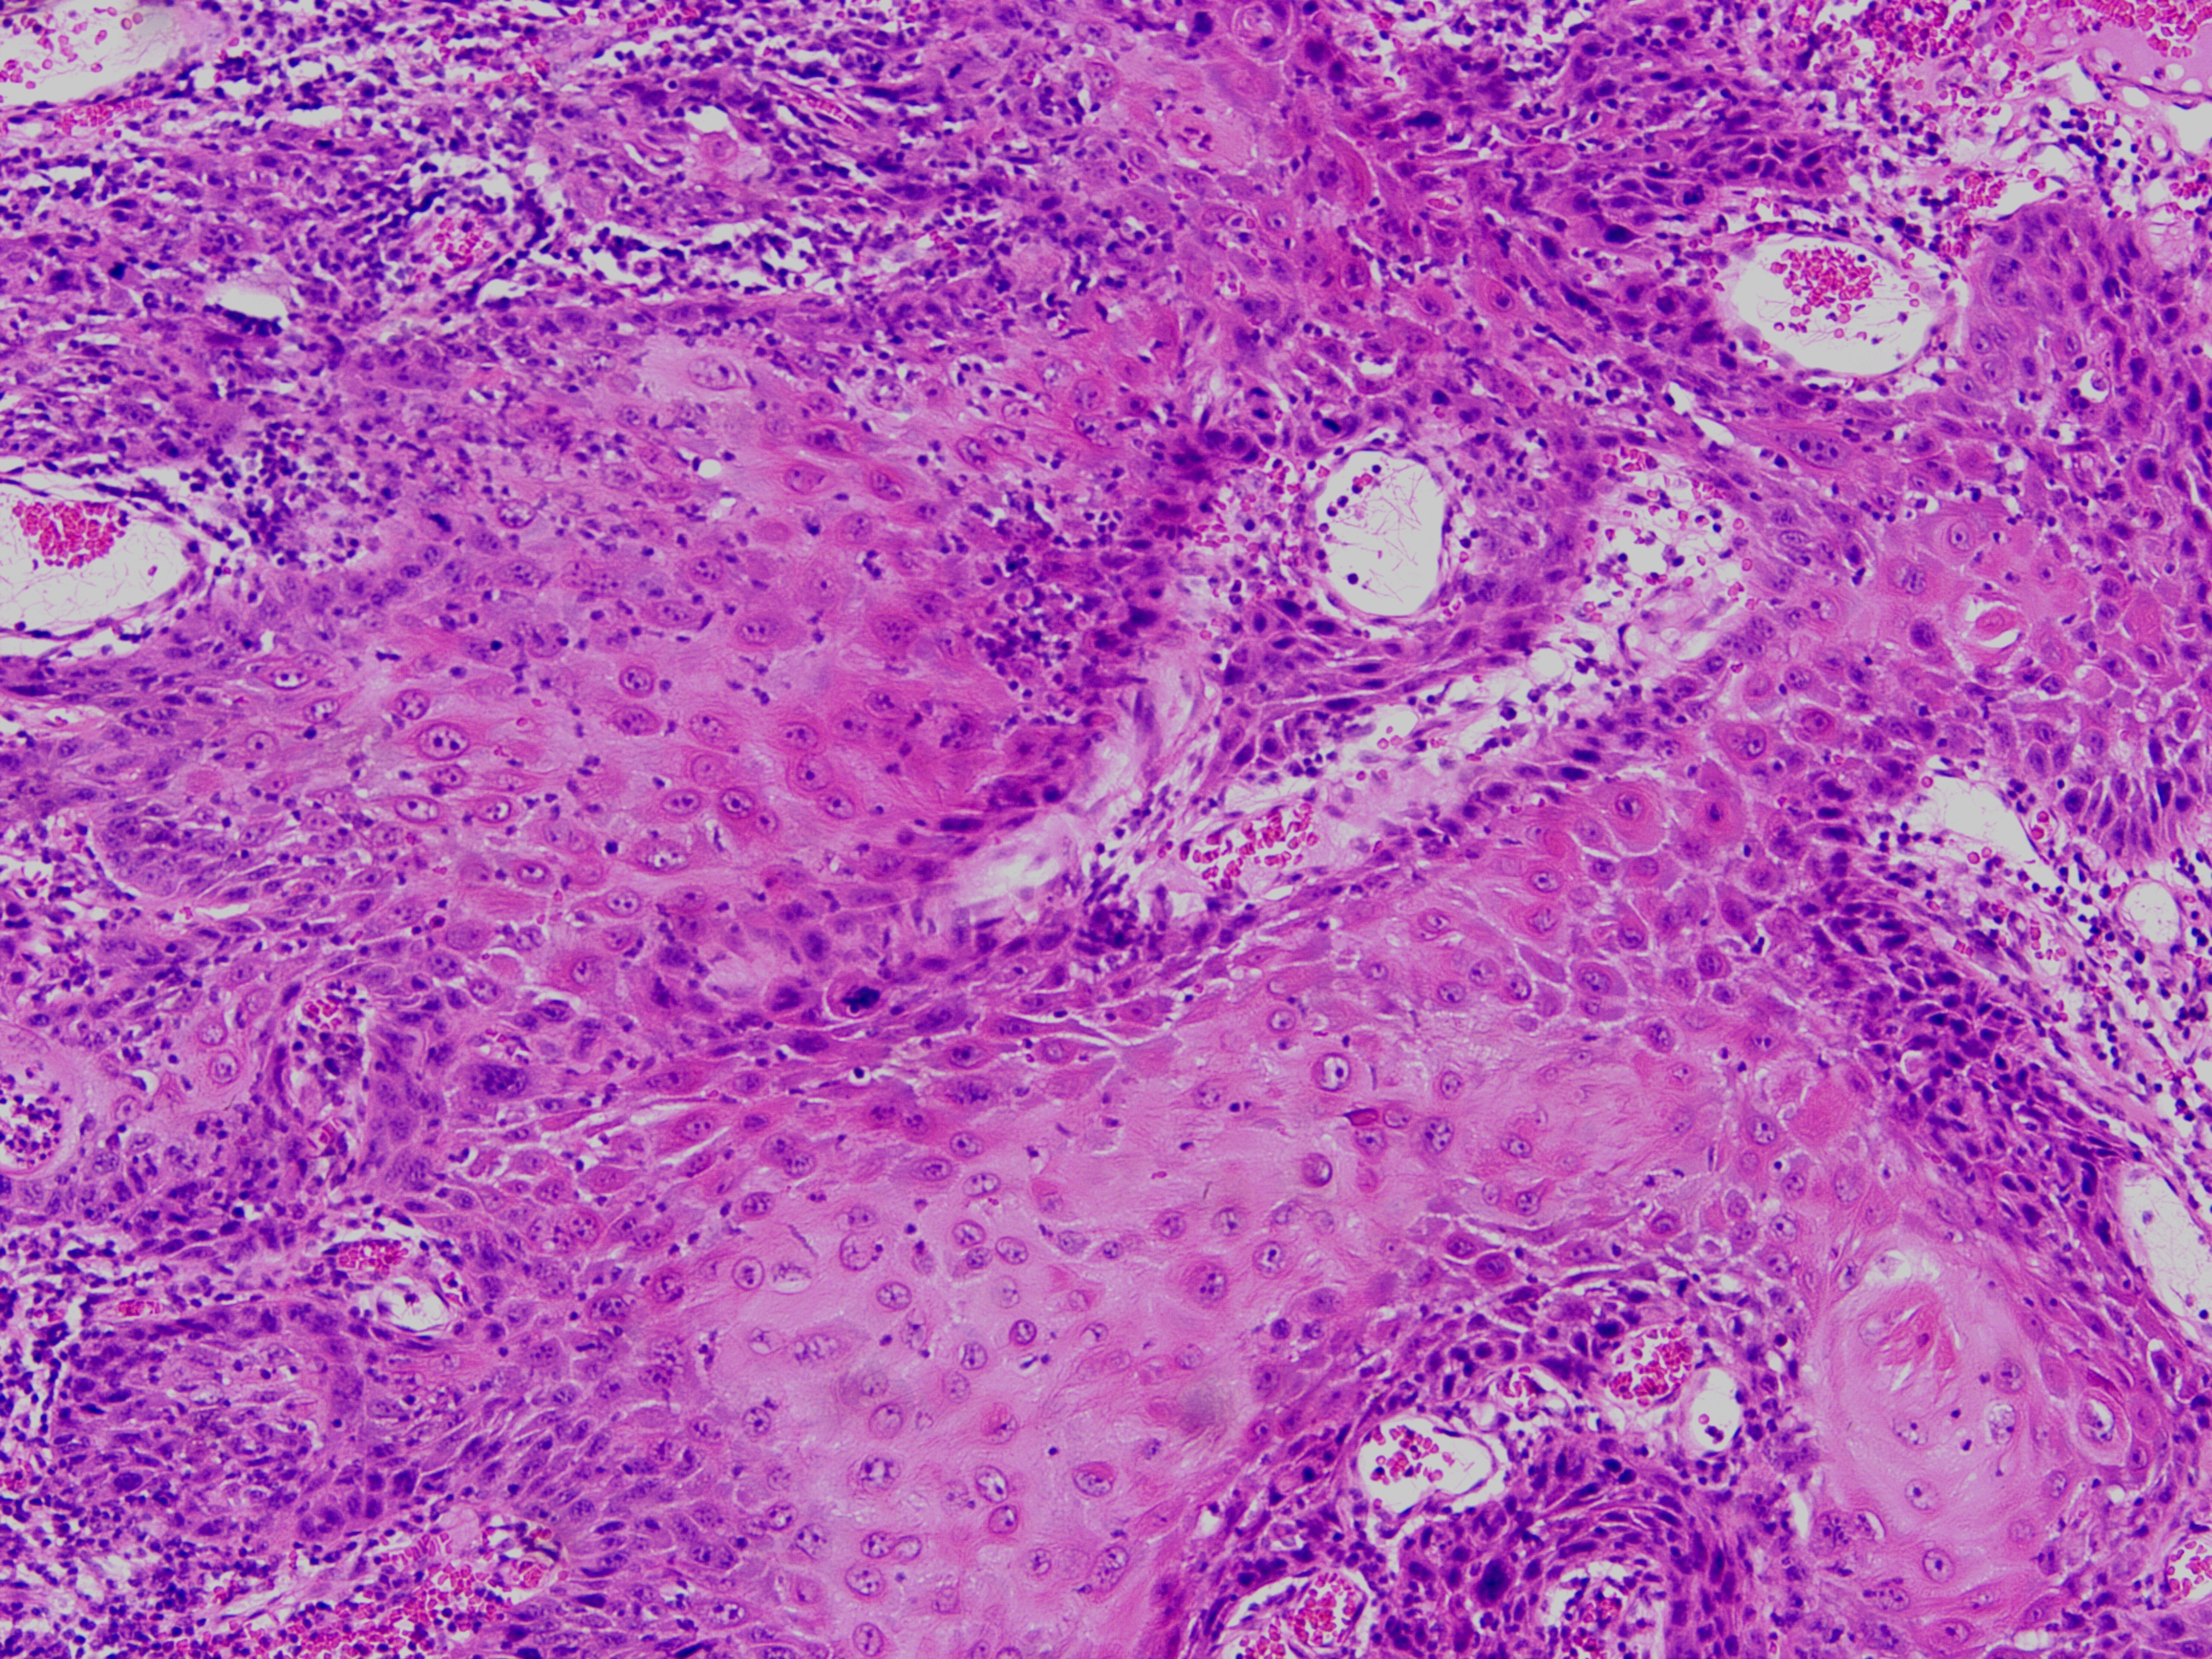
Image 1: H&E stain, 10x objective.
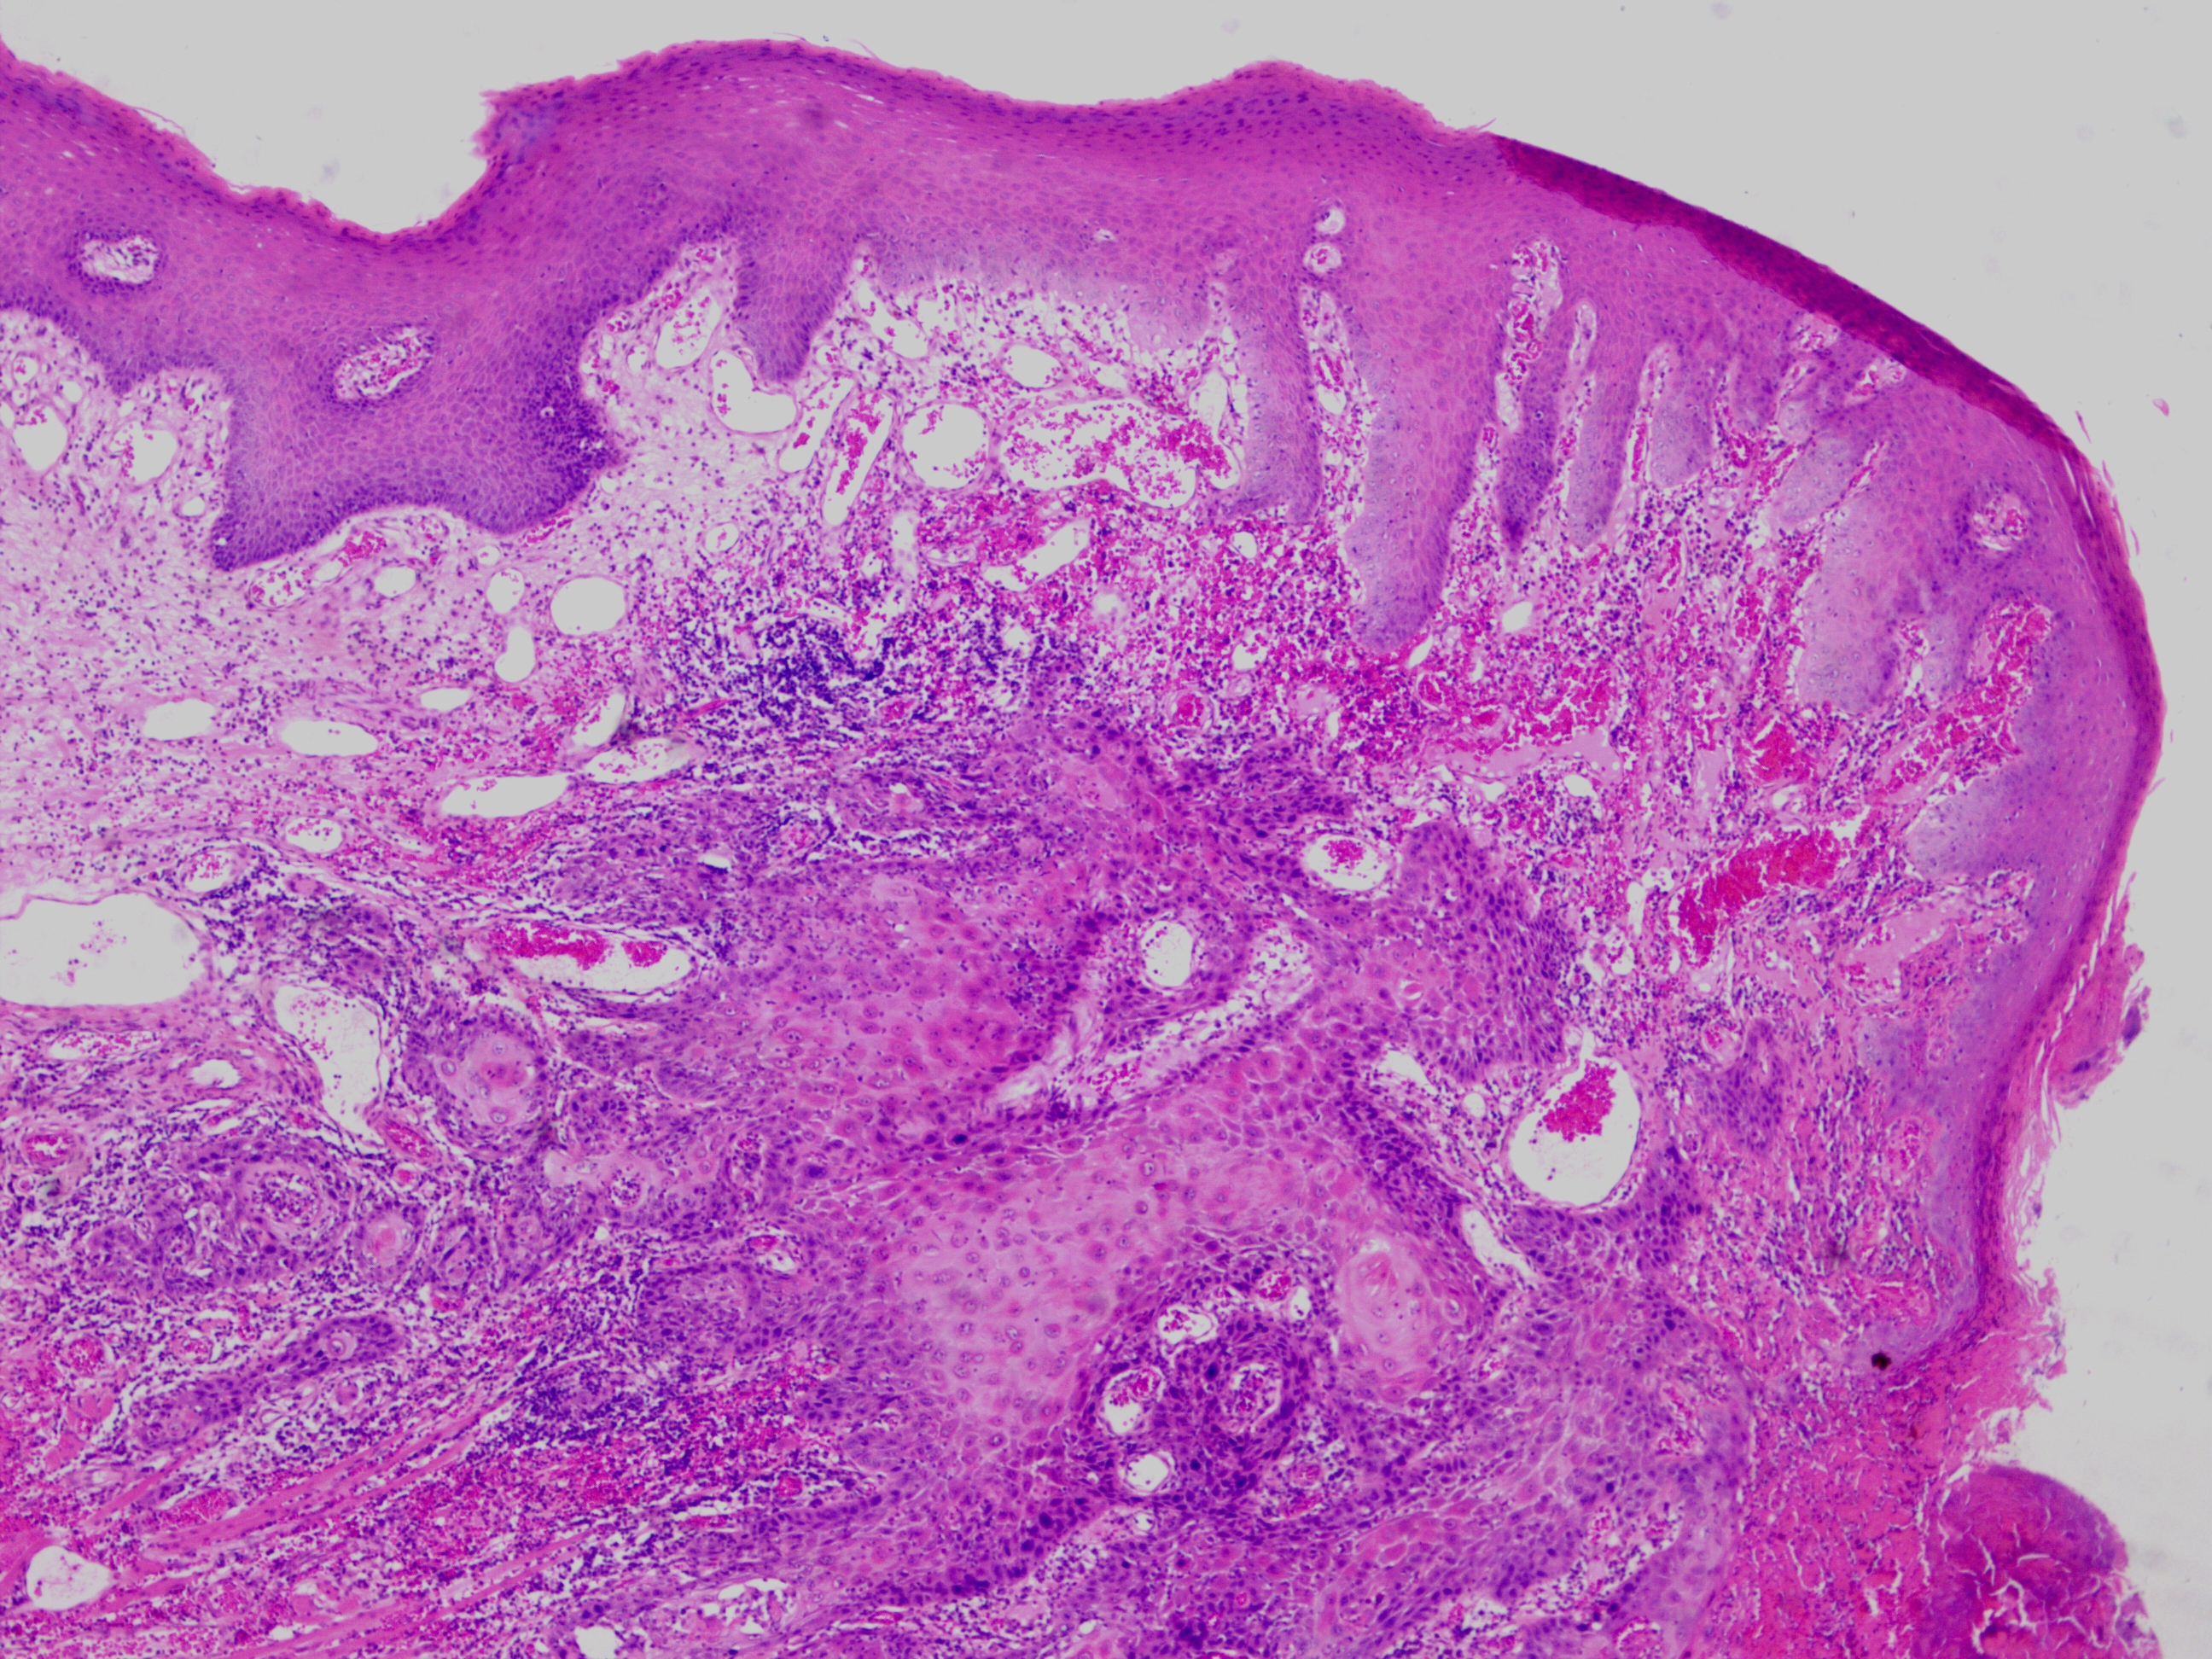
Image 2: H&E stain, 4x objective.
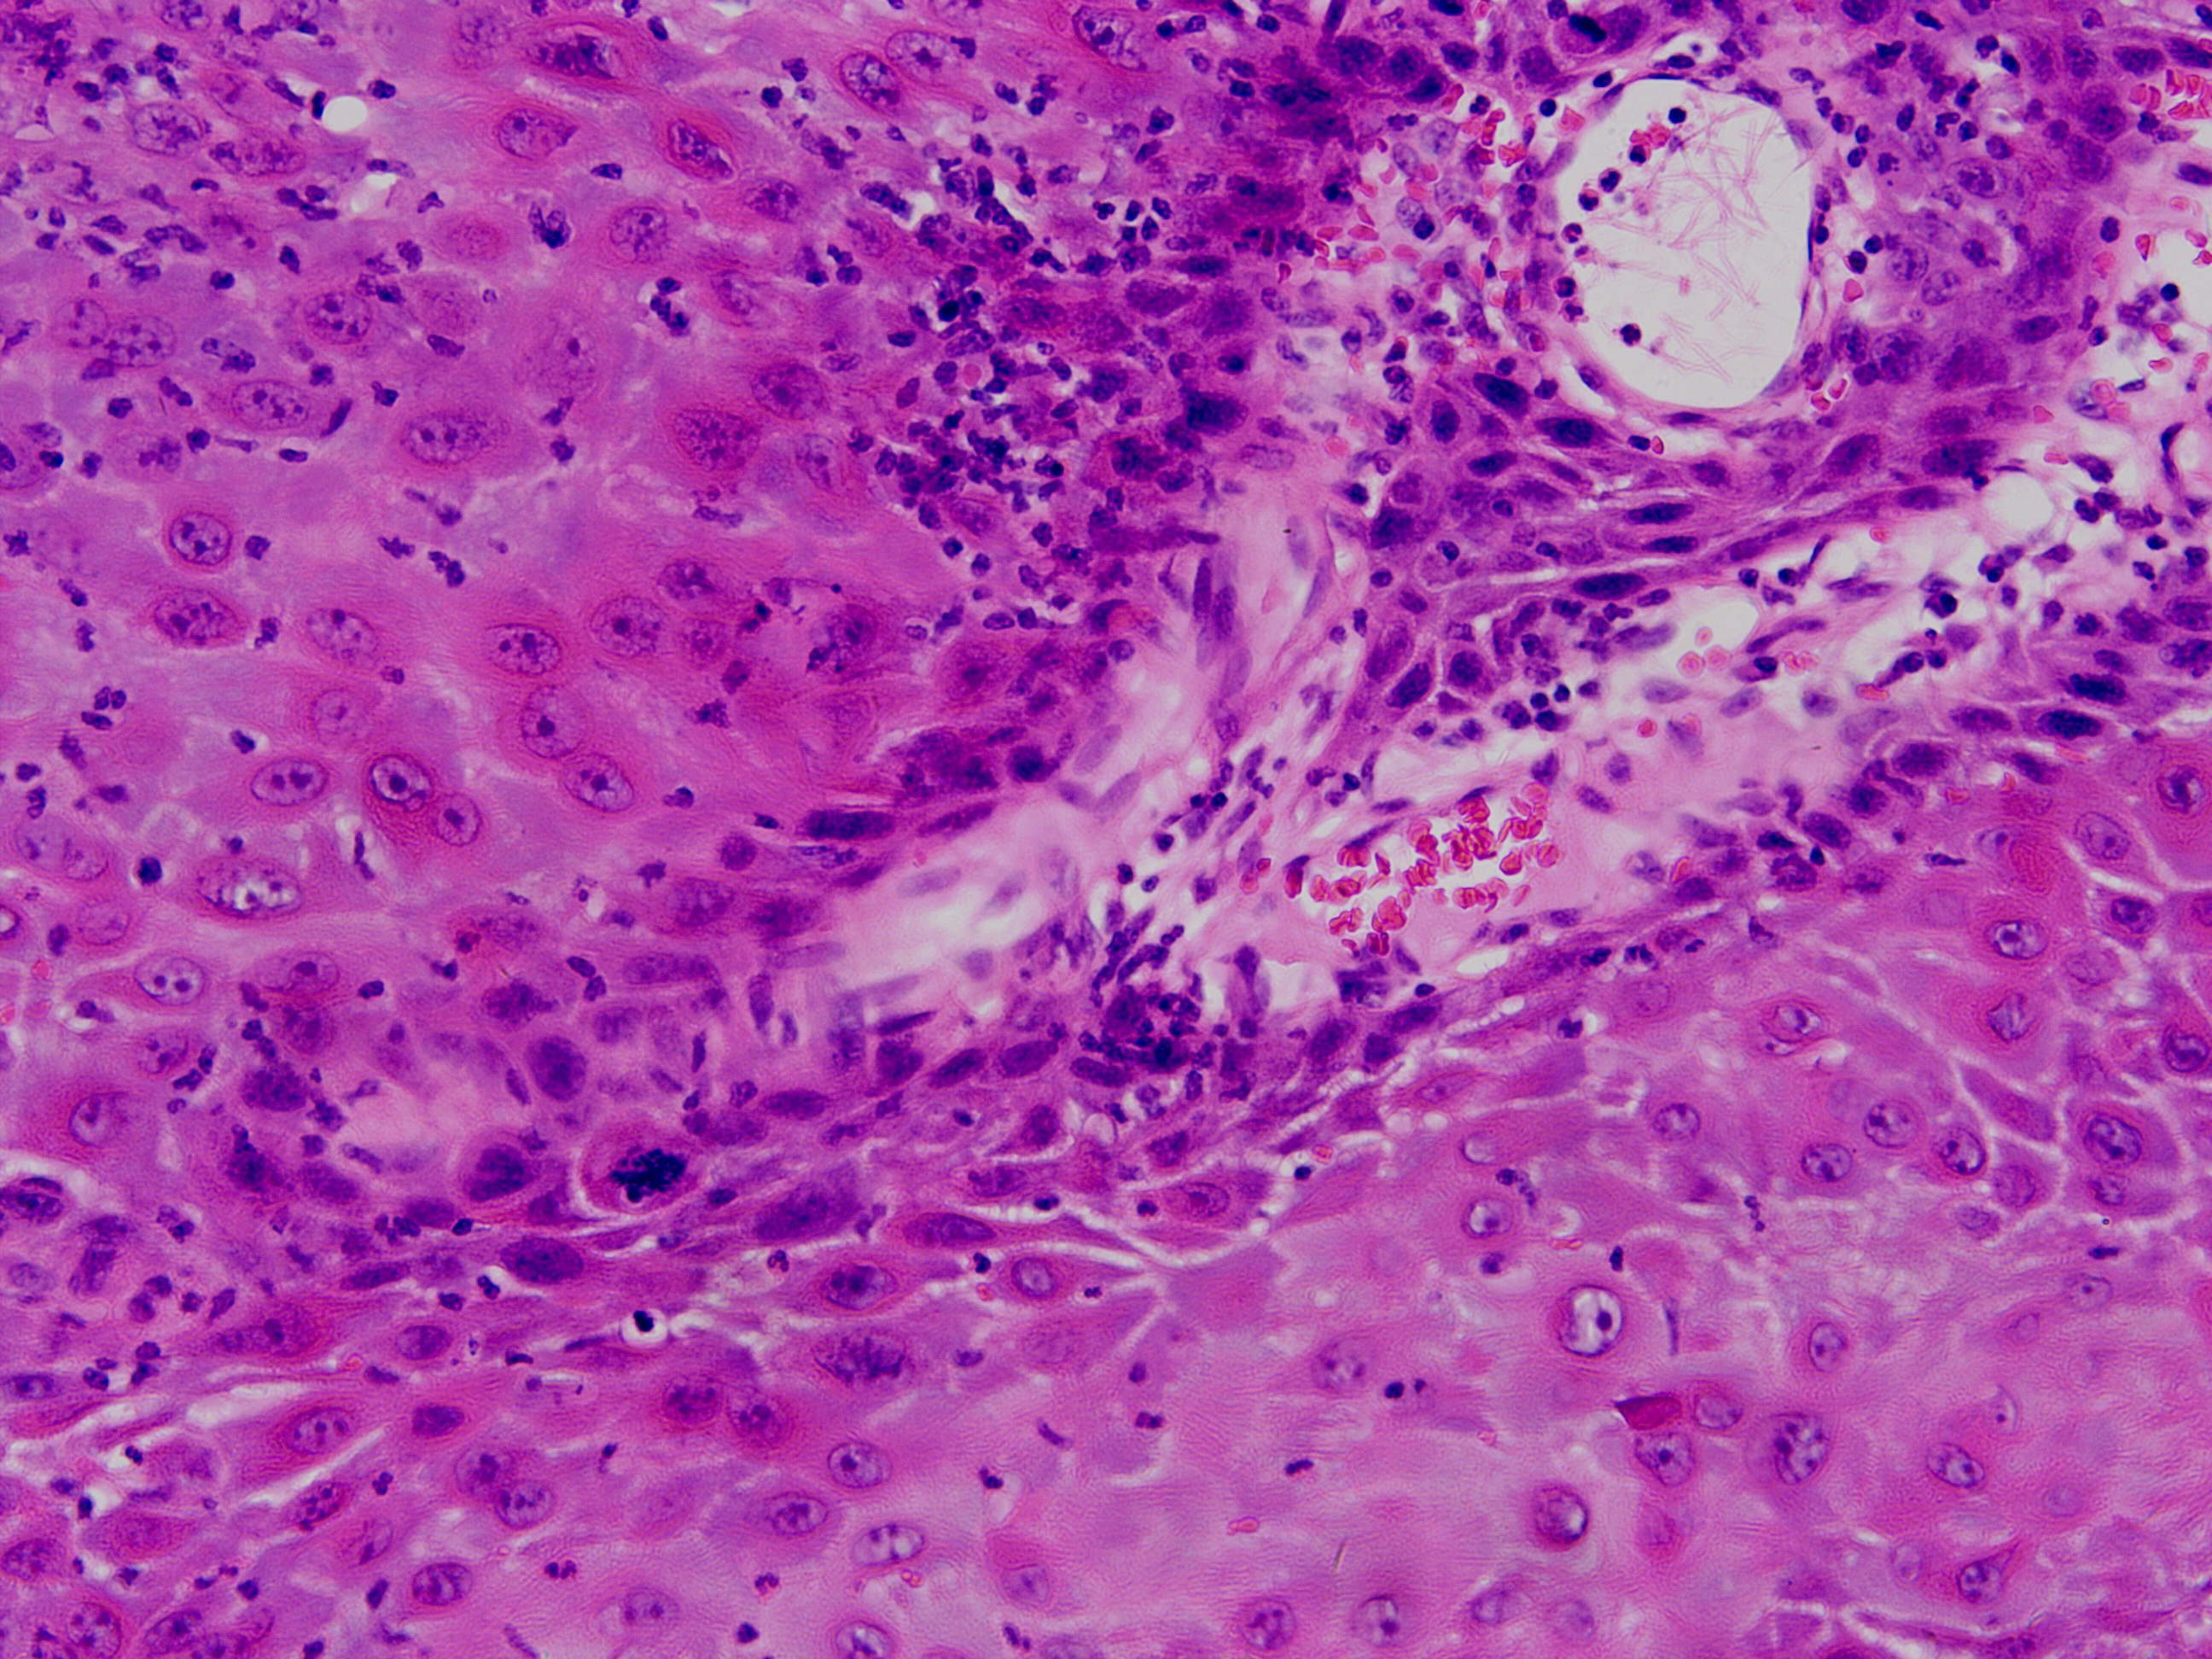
Image 3: H&E stain, 20x objective.
Light microscopy, hematoxylin and eosin stain, tissue from the tongue. In view is the tumor.
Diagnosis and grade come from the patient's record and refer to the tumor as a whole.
Pathology gave a diagnosis of squamous cell carcinoma, moderately differentiated.